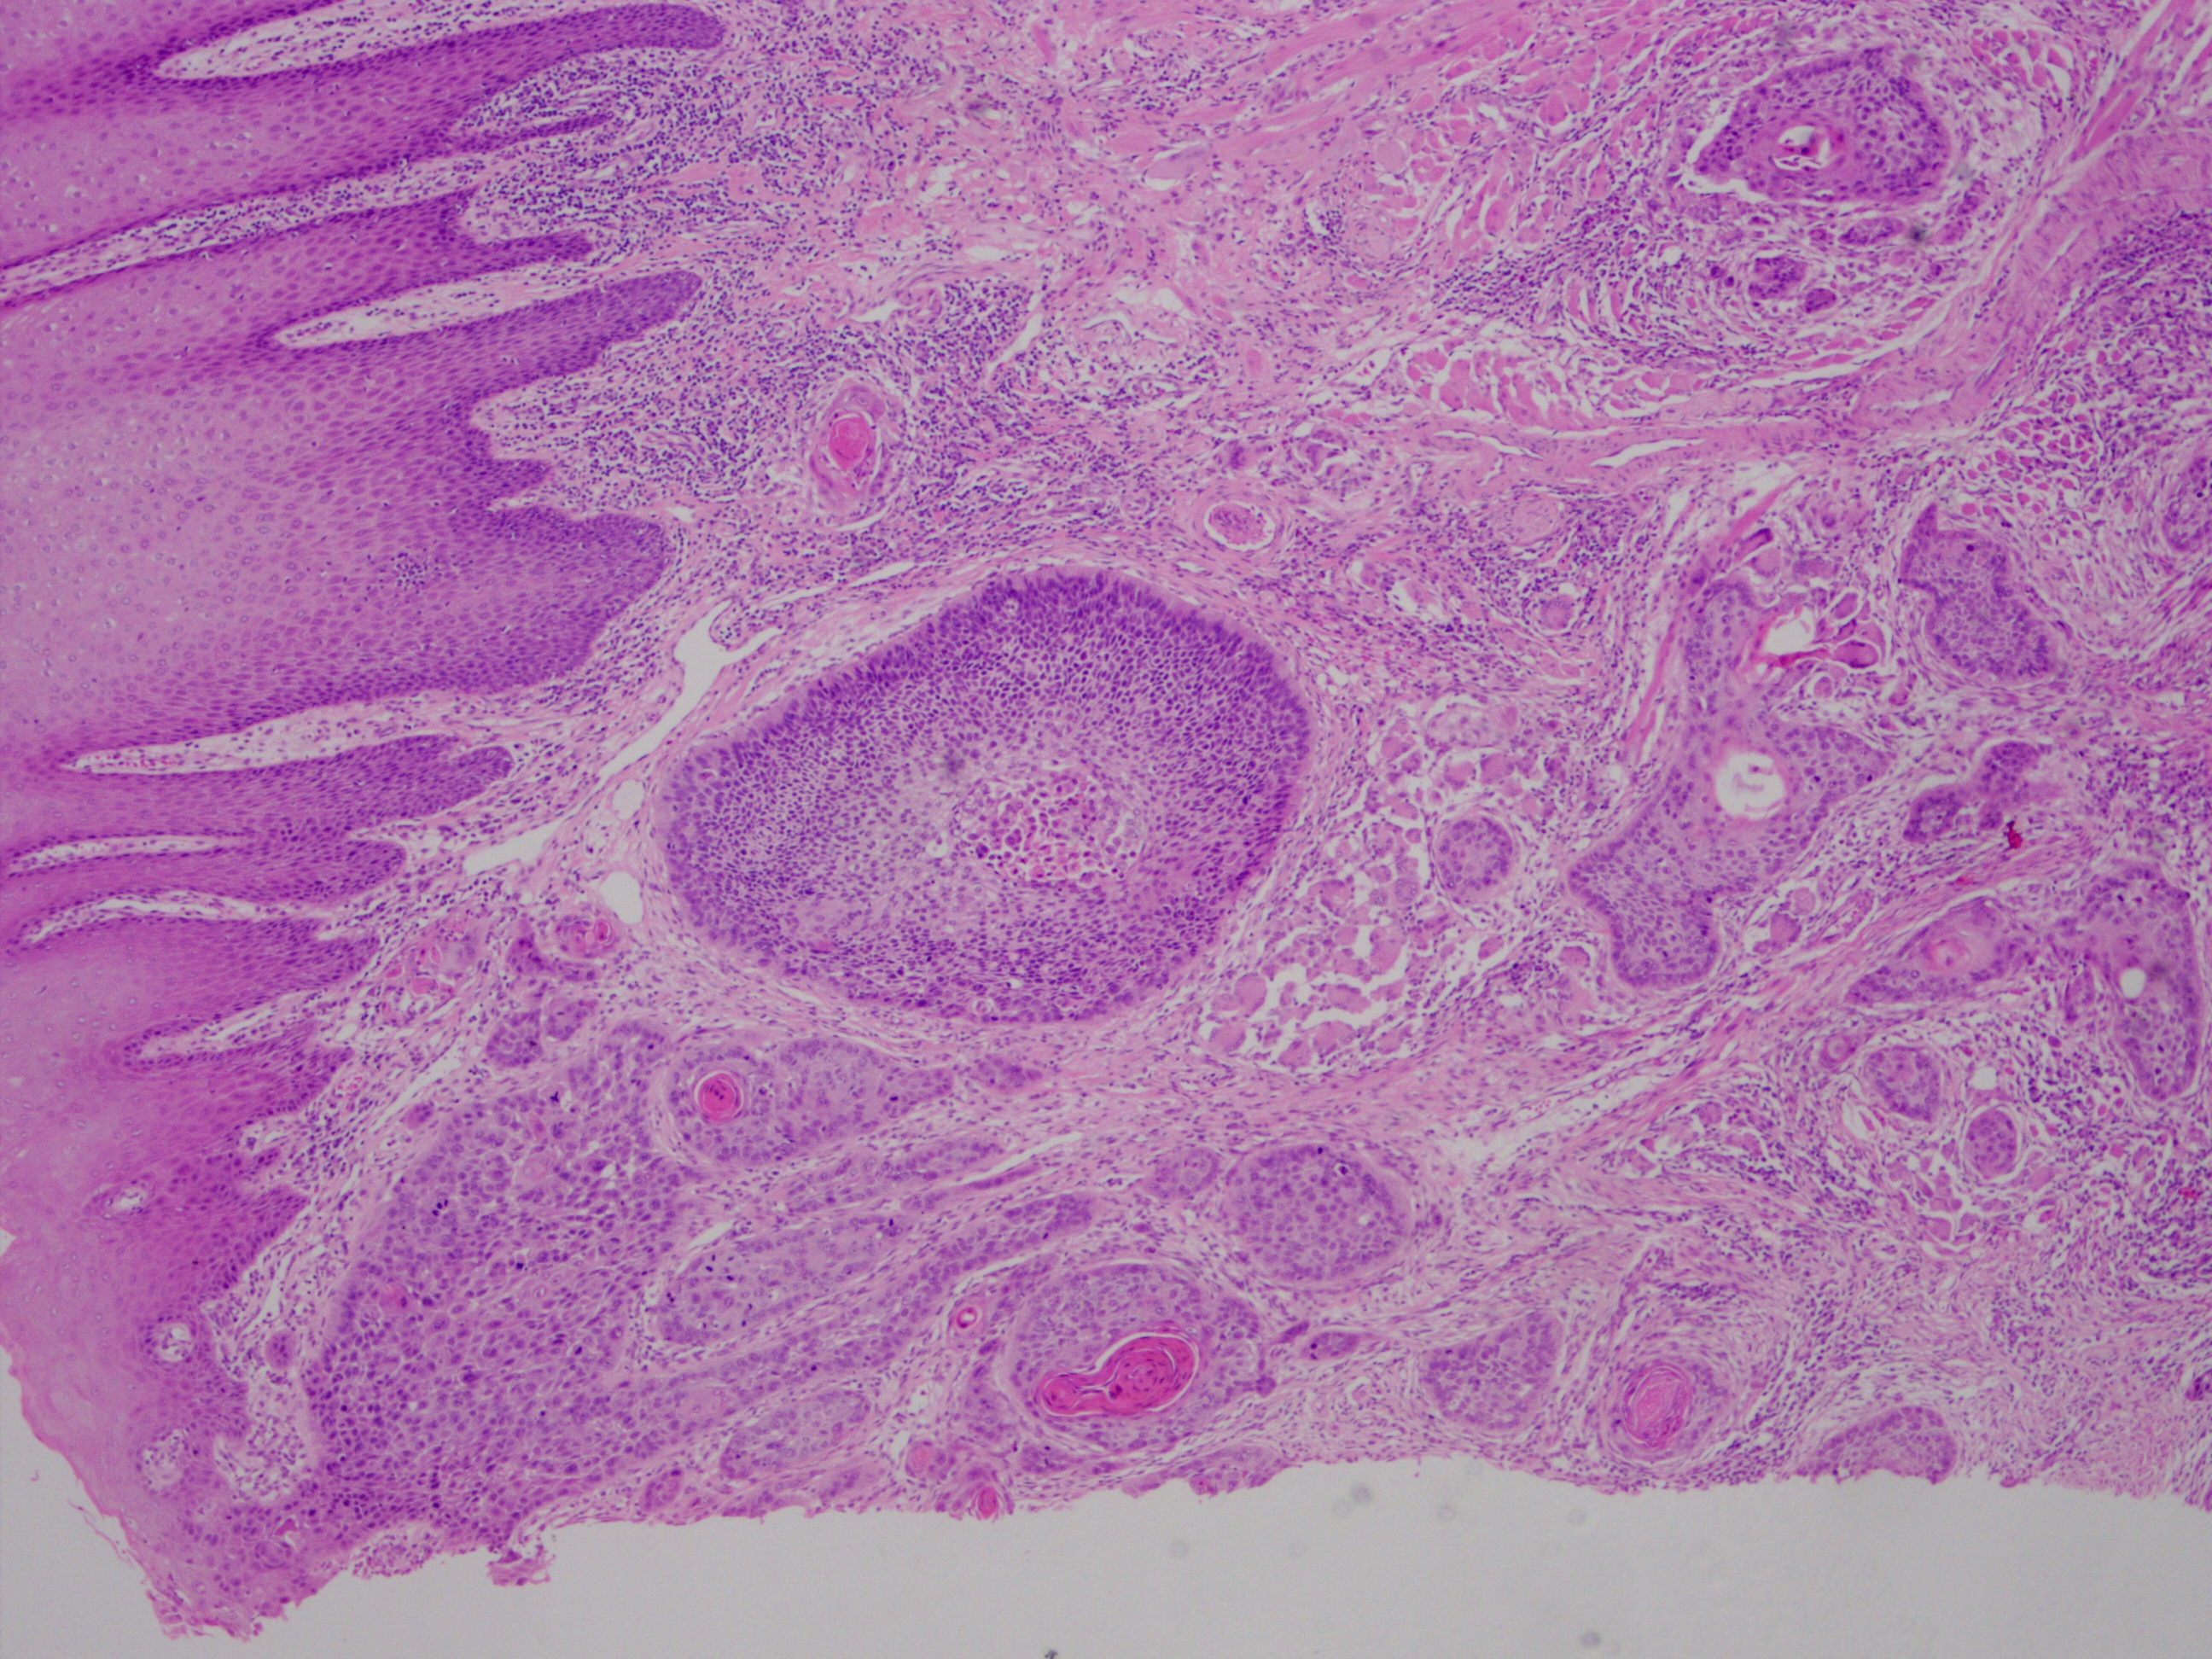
Image 1: H&E stain, original magnification x40.
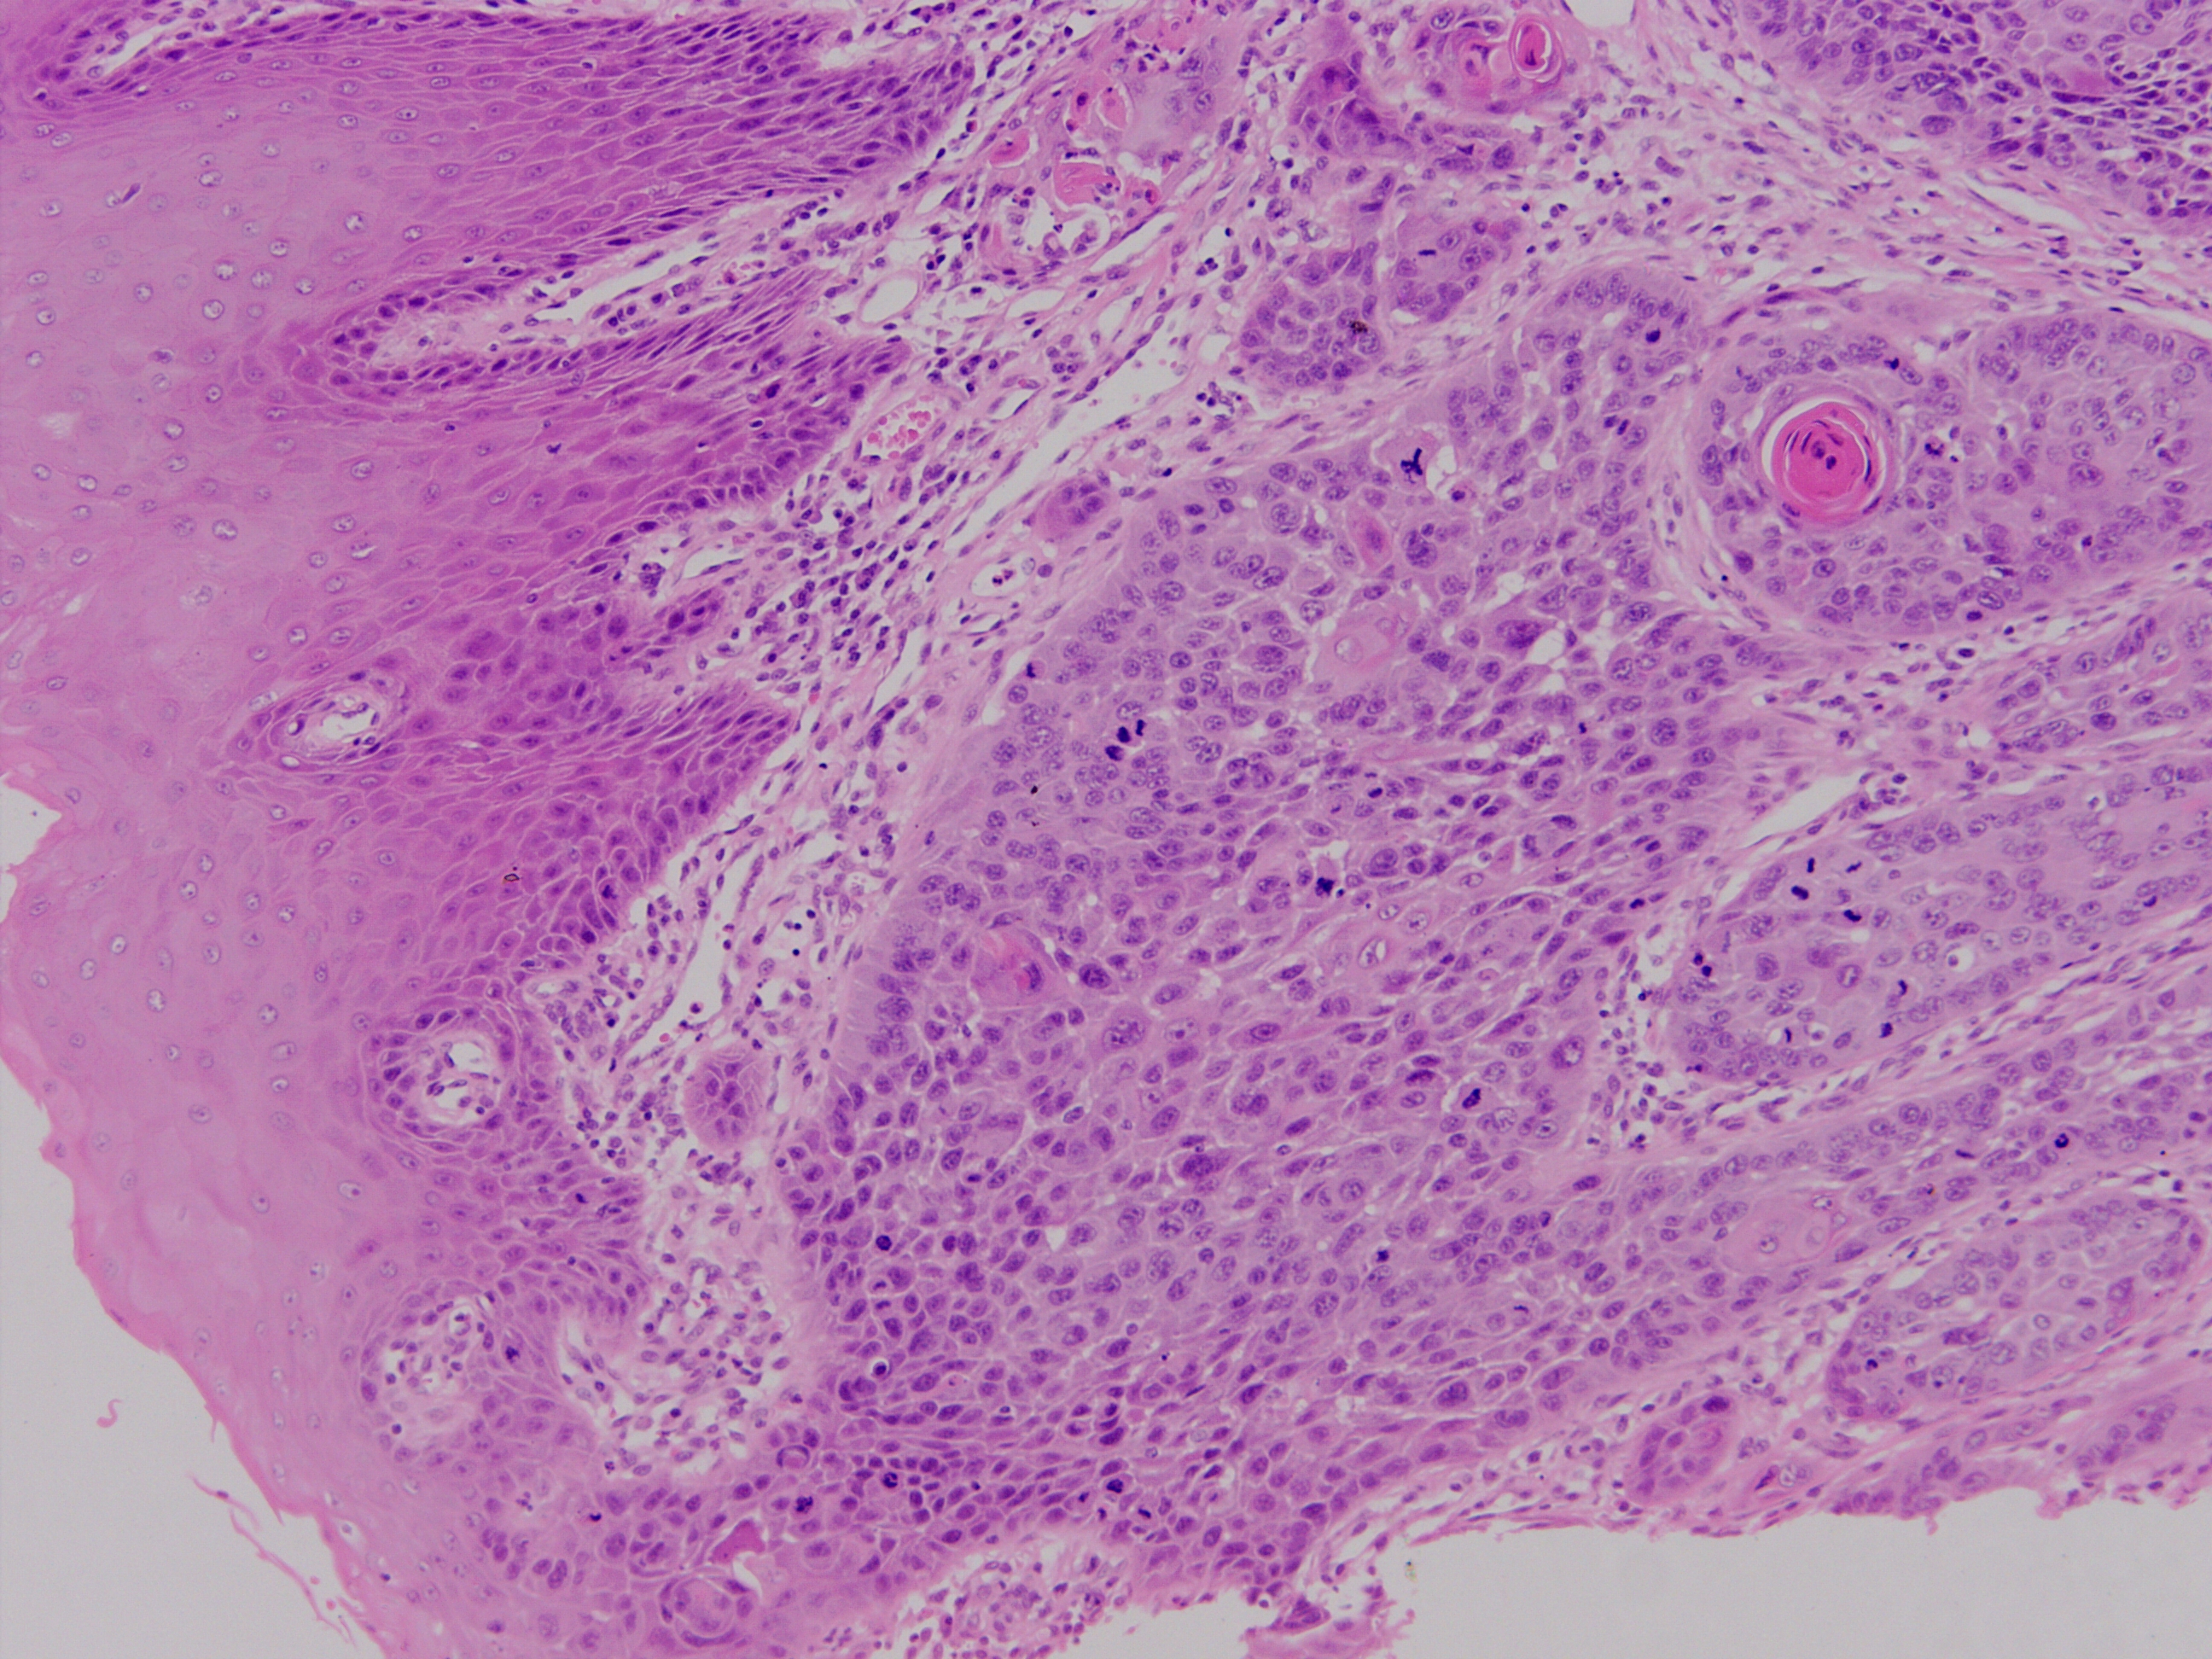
Image 2: H&E stain, original magnification x100.
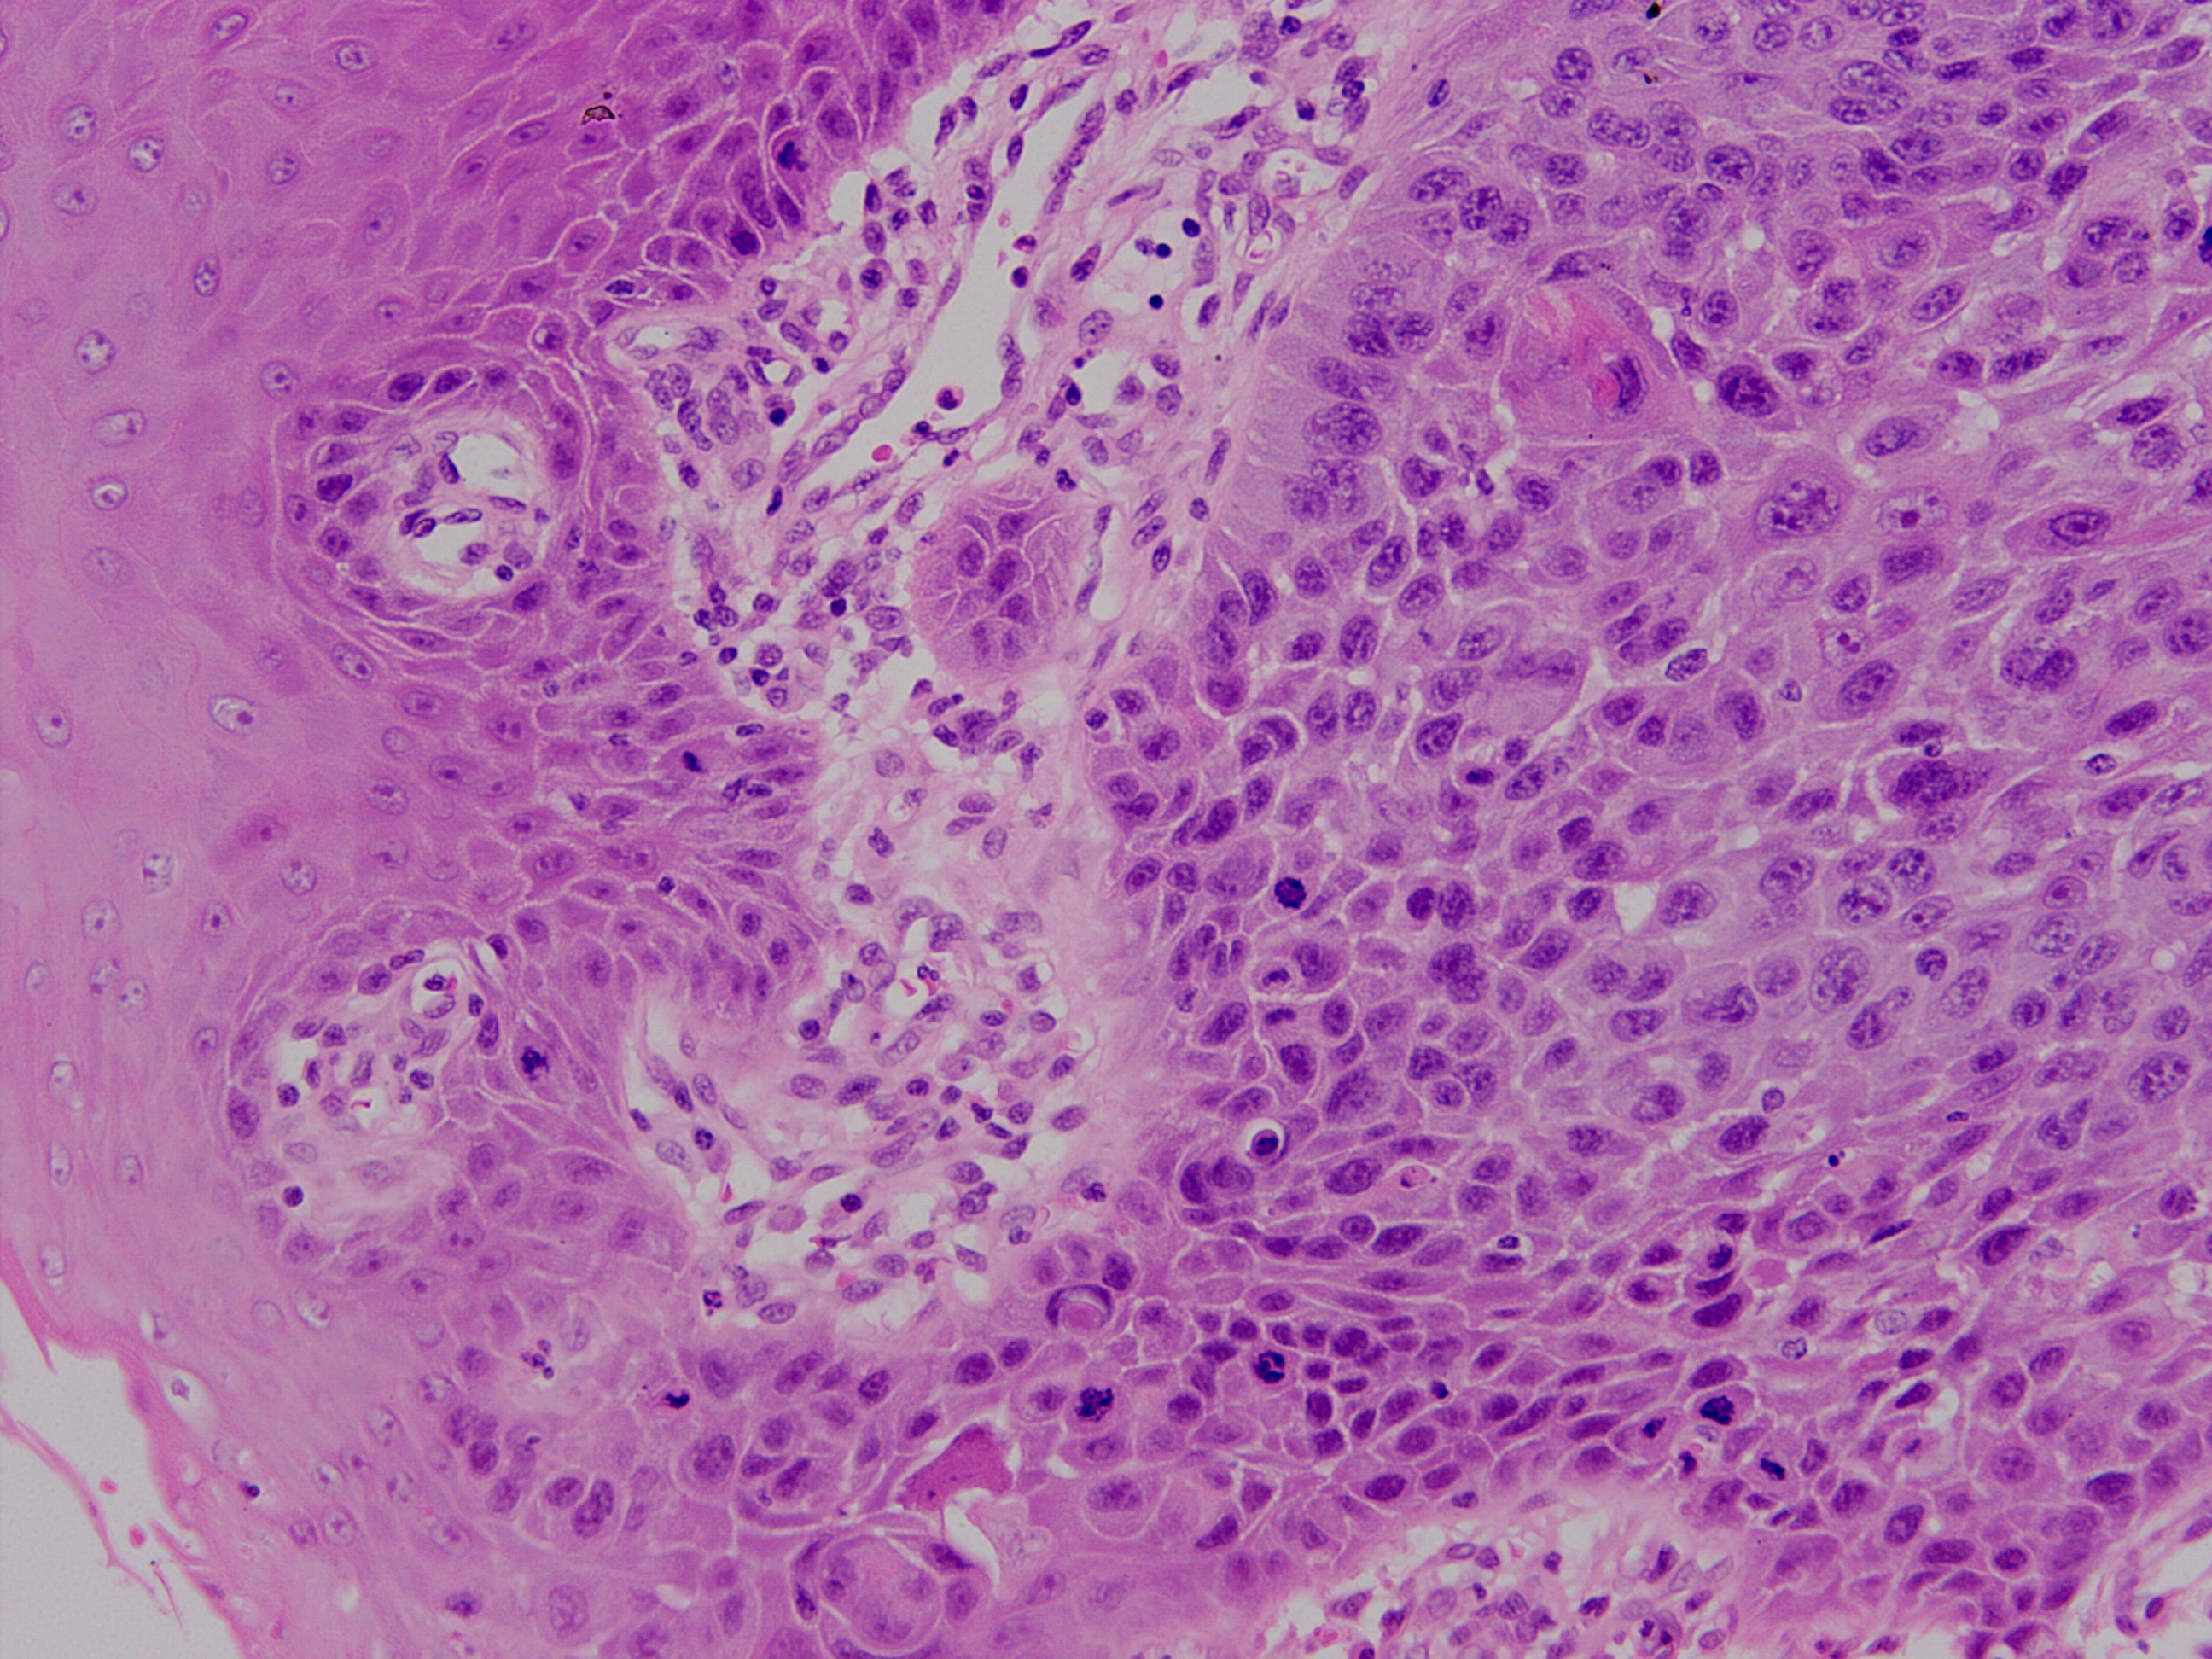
Image 3: H&E stain, original magnification x200.
H&E-stained tissue from a patient who had surgery for a lesion of the oropharynx or palate. The photos show the lesion.
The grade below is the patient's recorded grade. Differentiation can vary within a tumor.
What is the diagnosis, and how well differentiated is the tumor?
Well differentiated squamous cell carcinoma.